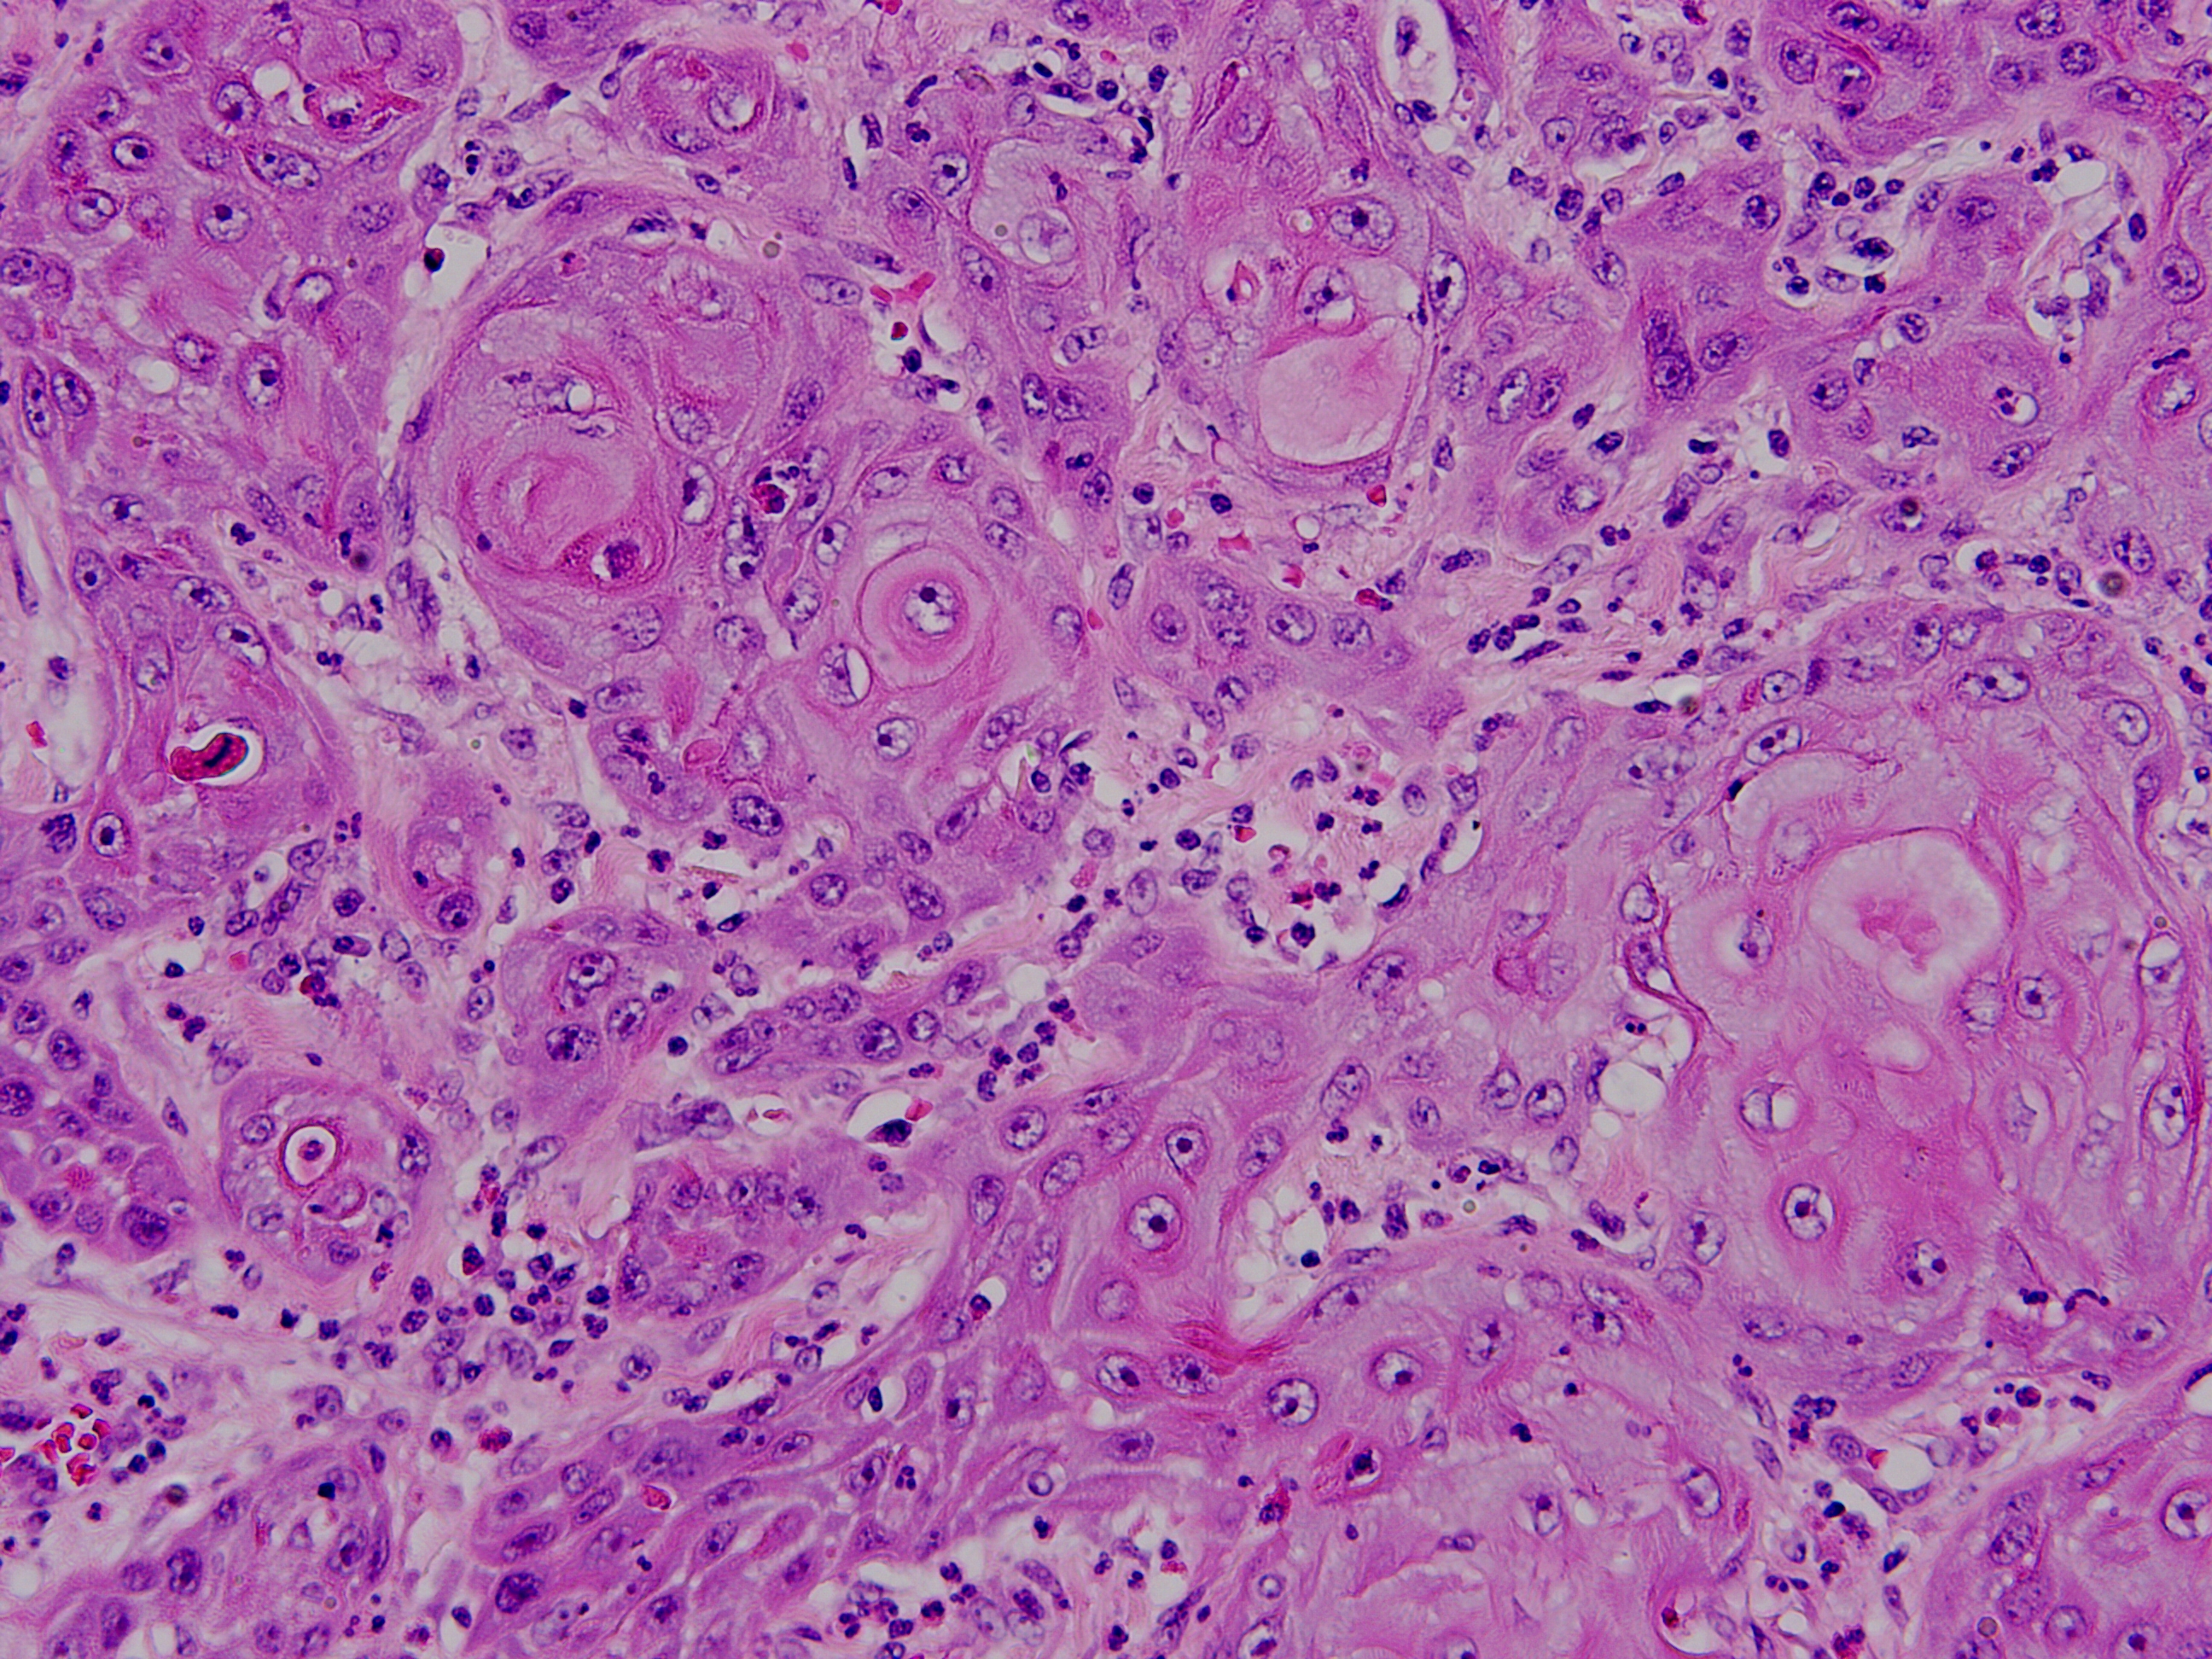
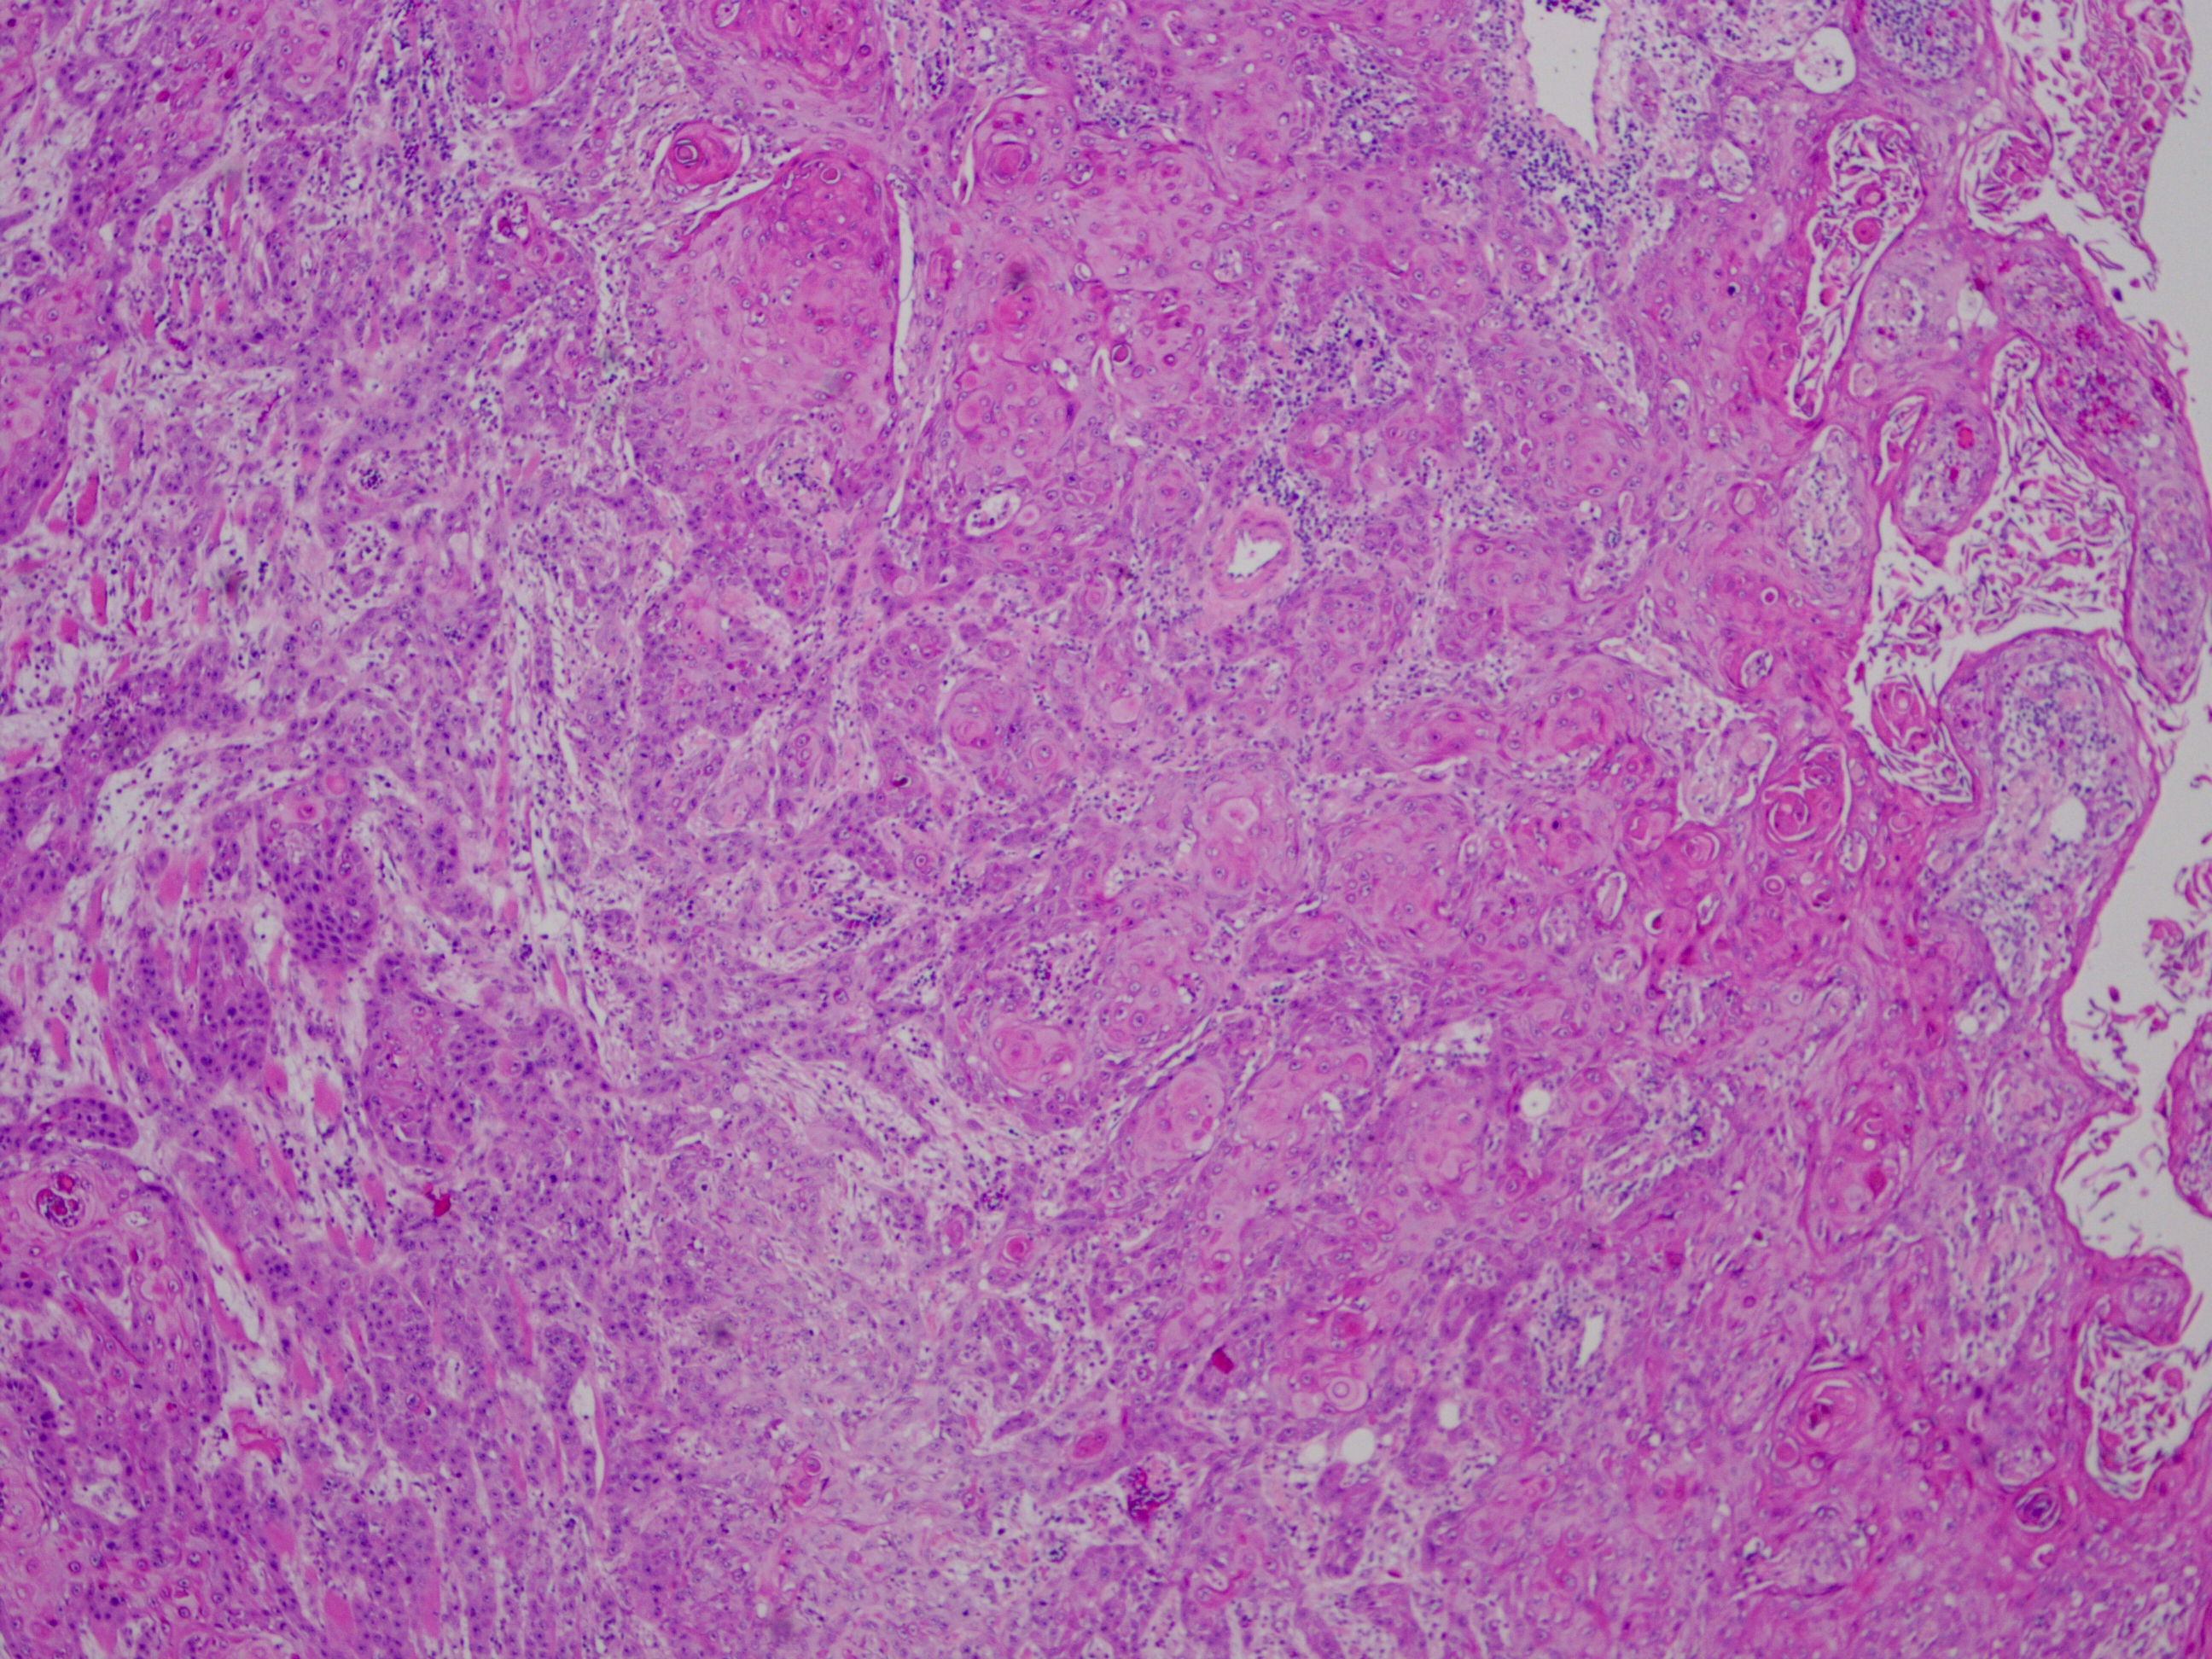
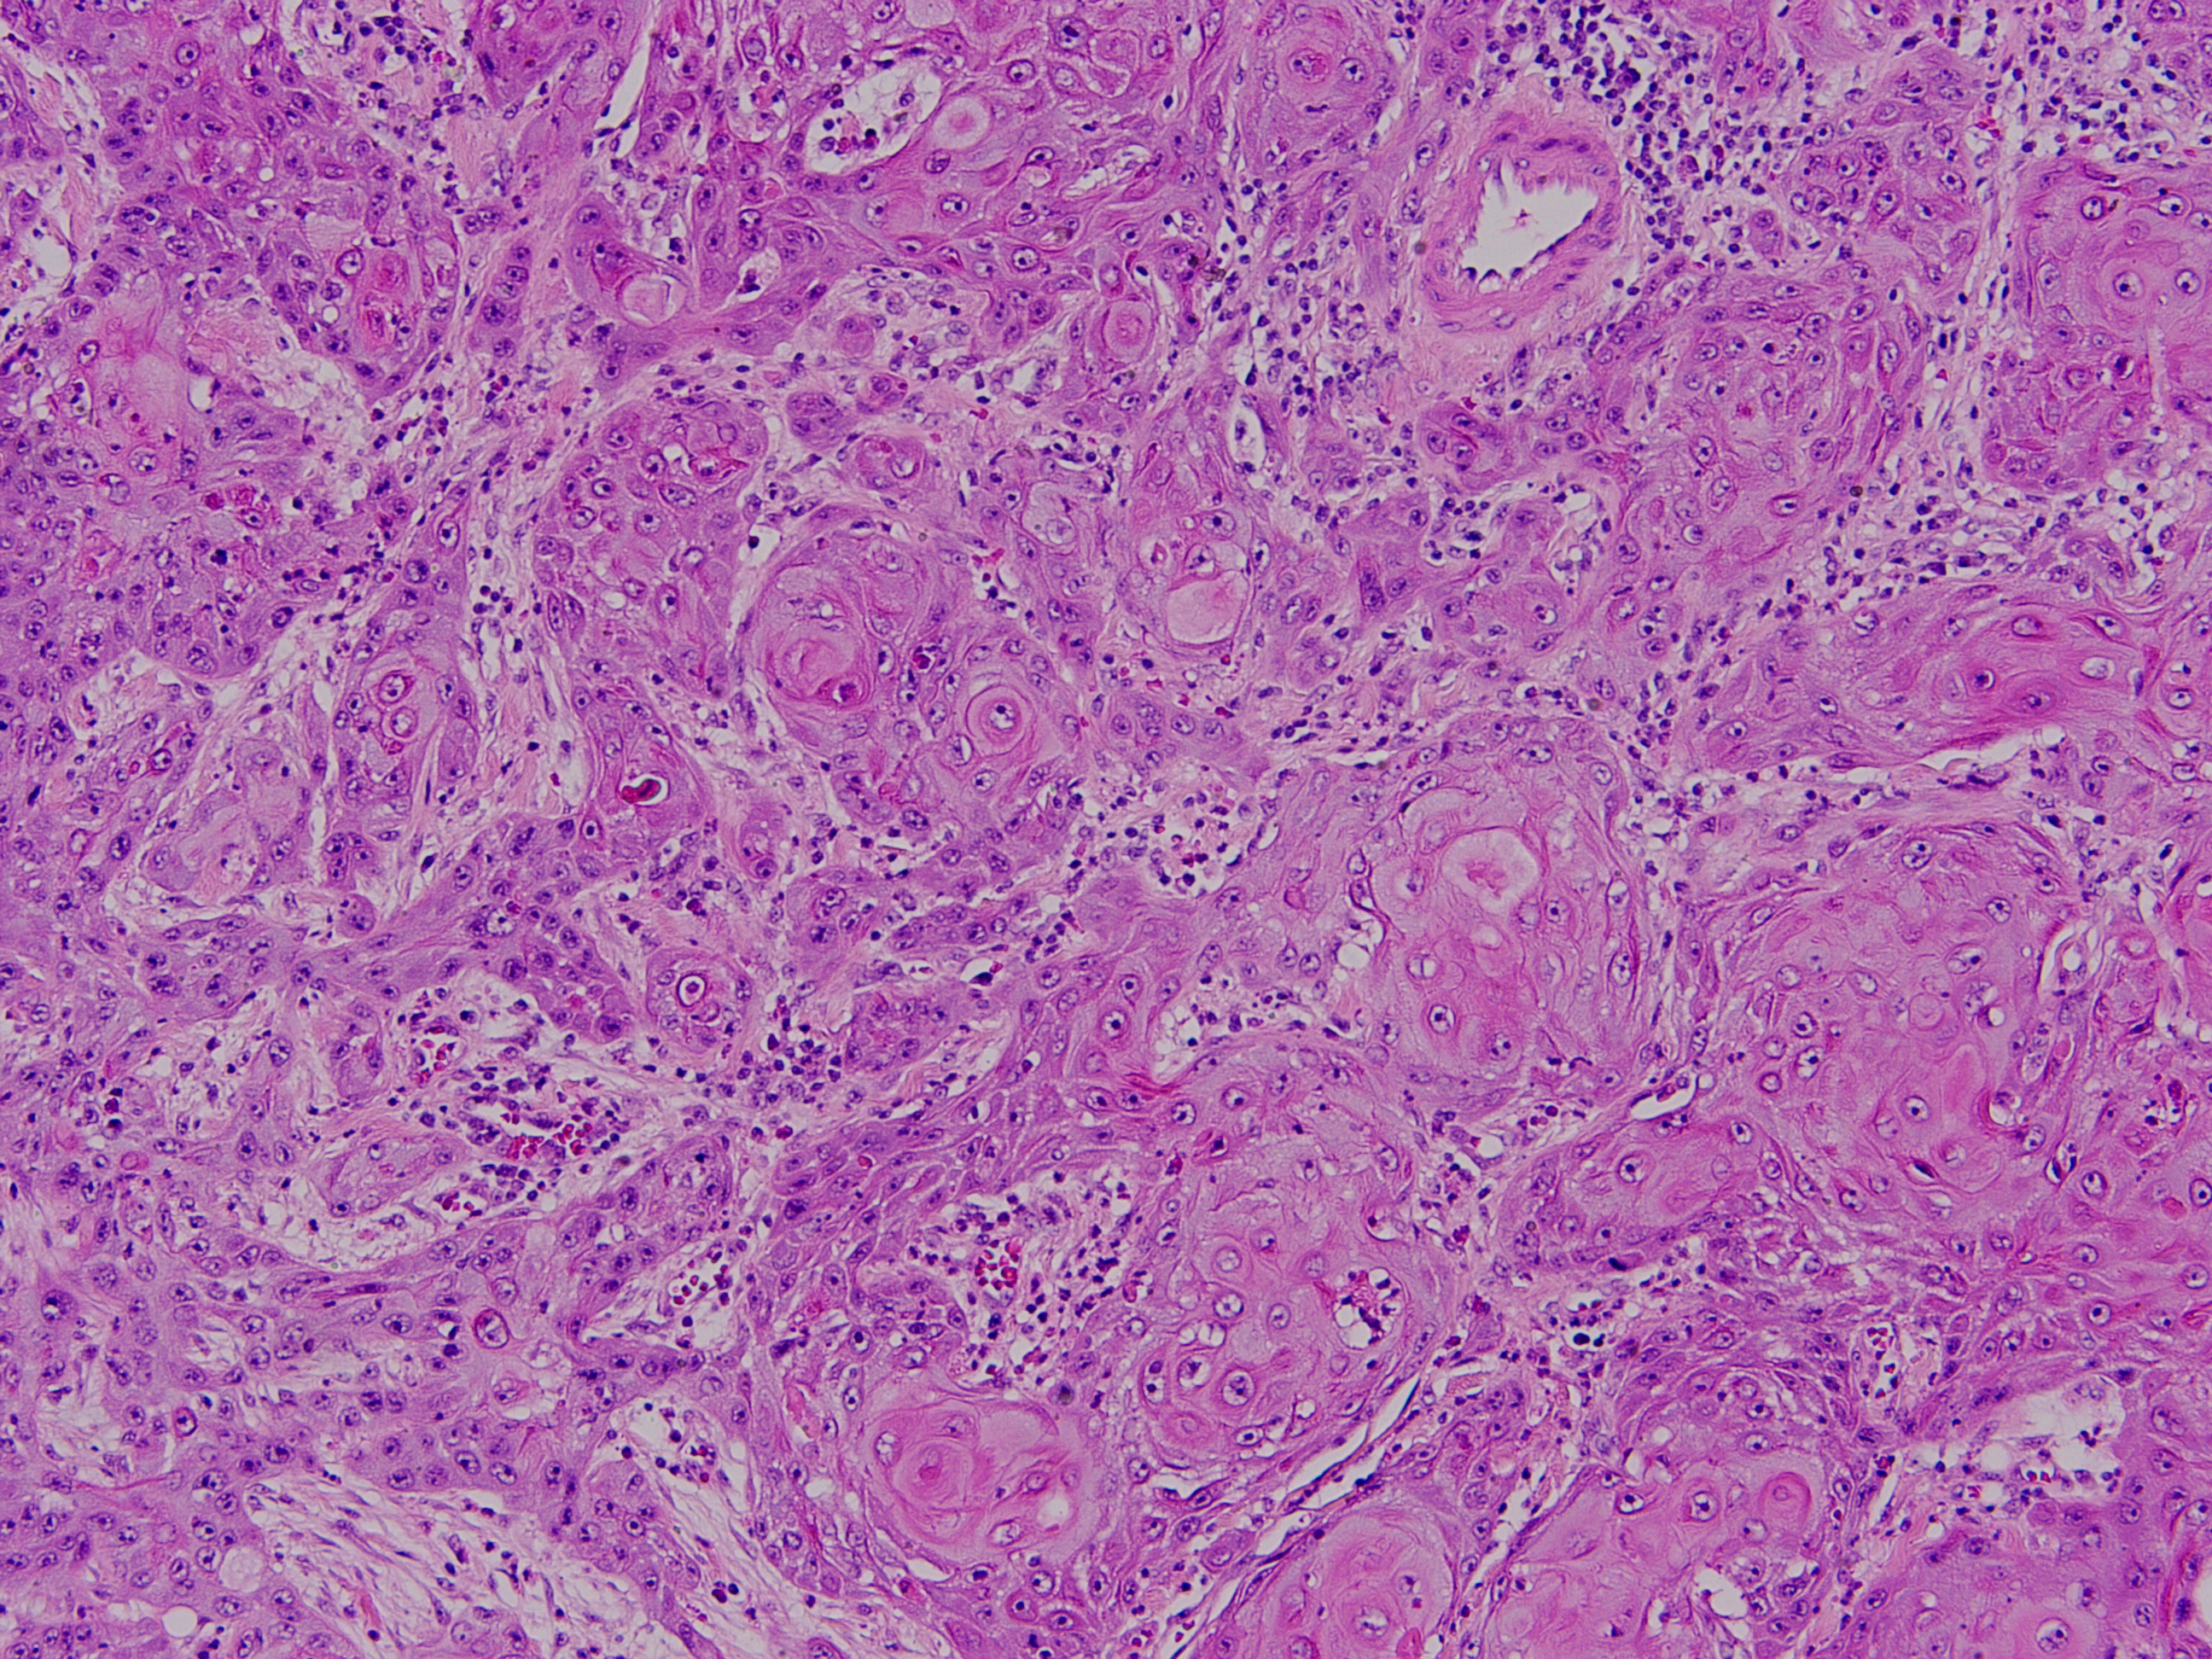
Hematoxylin and eosin section from the gingiva or jaw, with the core of the tumor photographed through the microscope at ×200, ×40 and ×100, in that order.
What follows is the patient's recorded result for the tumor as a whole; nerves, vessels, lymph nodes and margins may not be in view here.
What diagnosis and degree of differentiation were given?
Squamous cell carcinoma (SCC), moderately differentiated.
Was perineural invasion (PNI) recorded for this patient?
Yes.
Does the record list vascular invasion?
No.
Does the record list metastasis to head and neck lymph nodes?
Yes.
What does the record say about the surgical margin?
Negative.